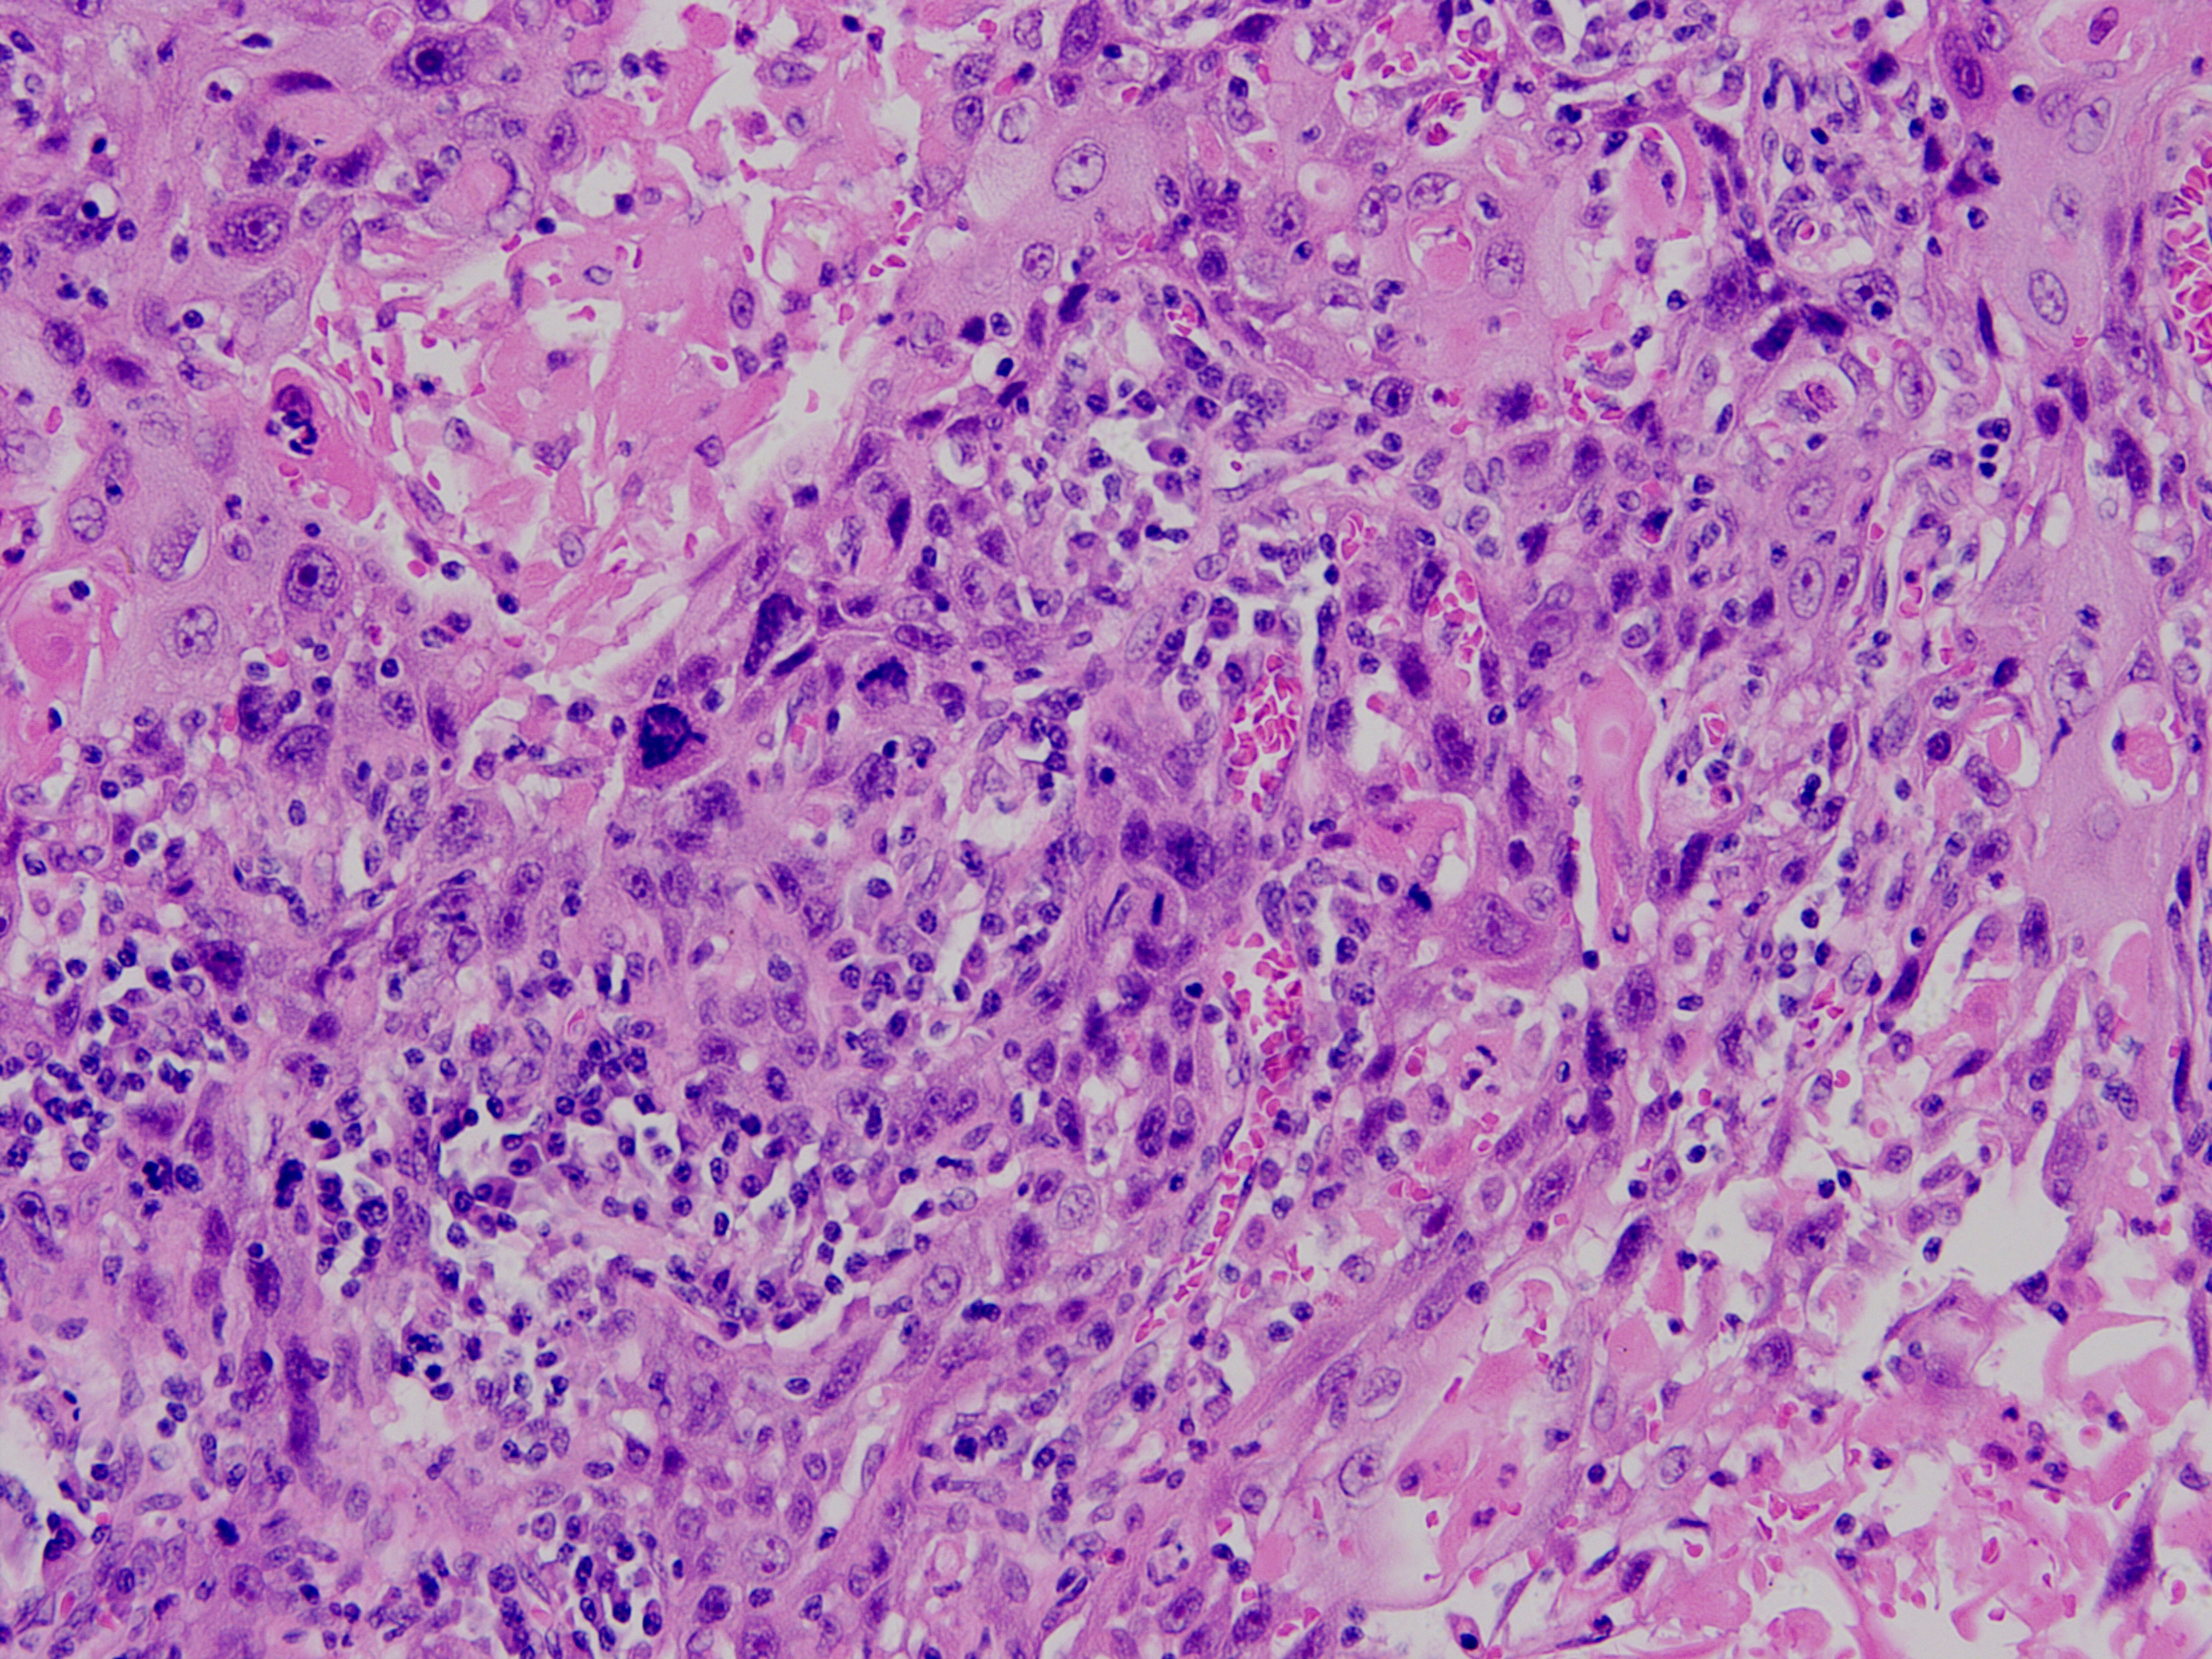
View 1: total magnification 200×.
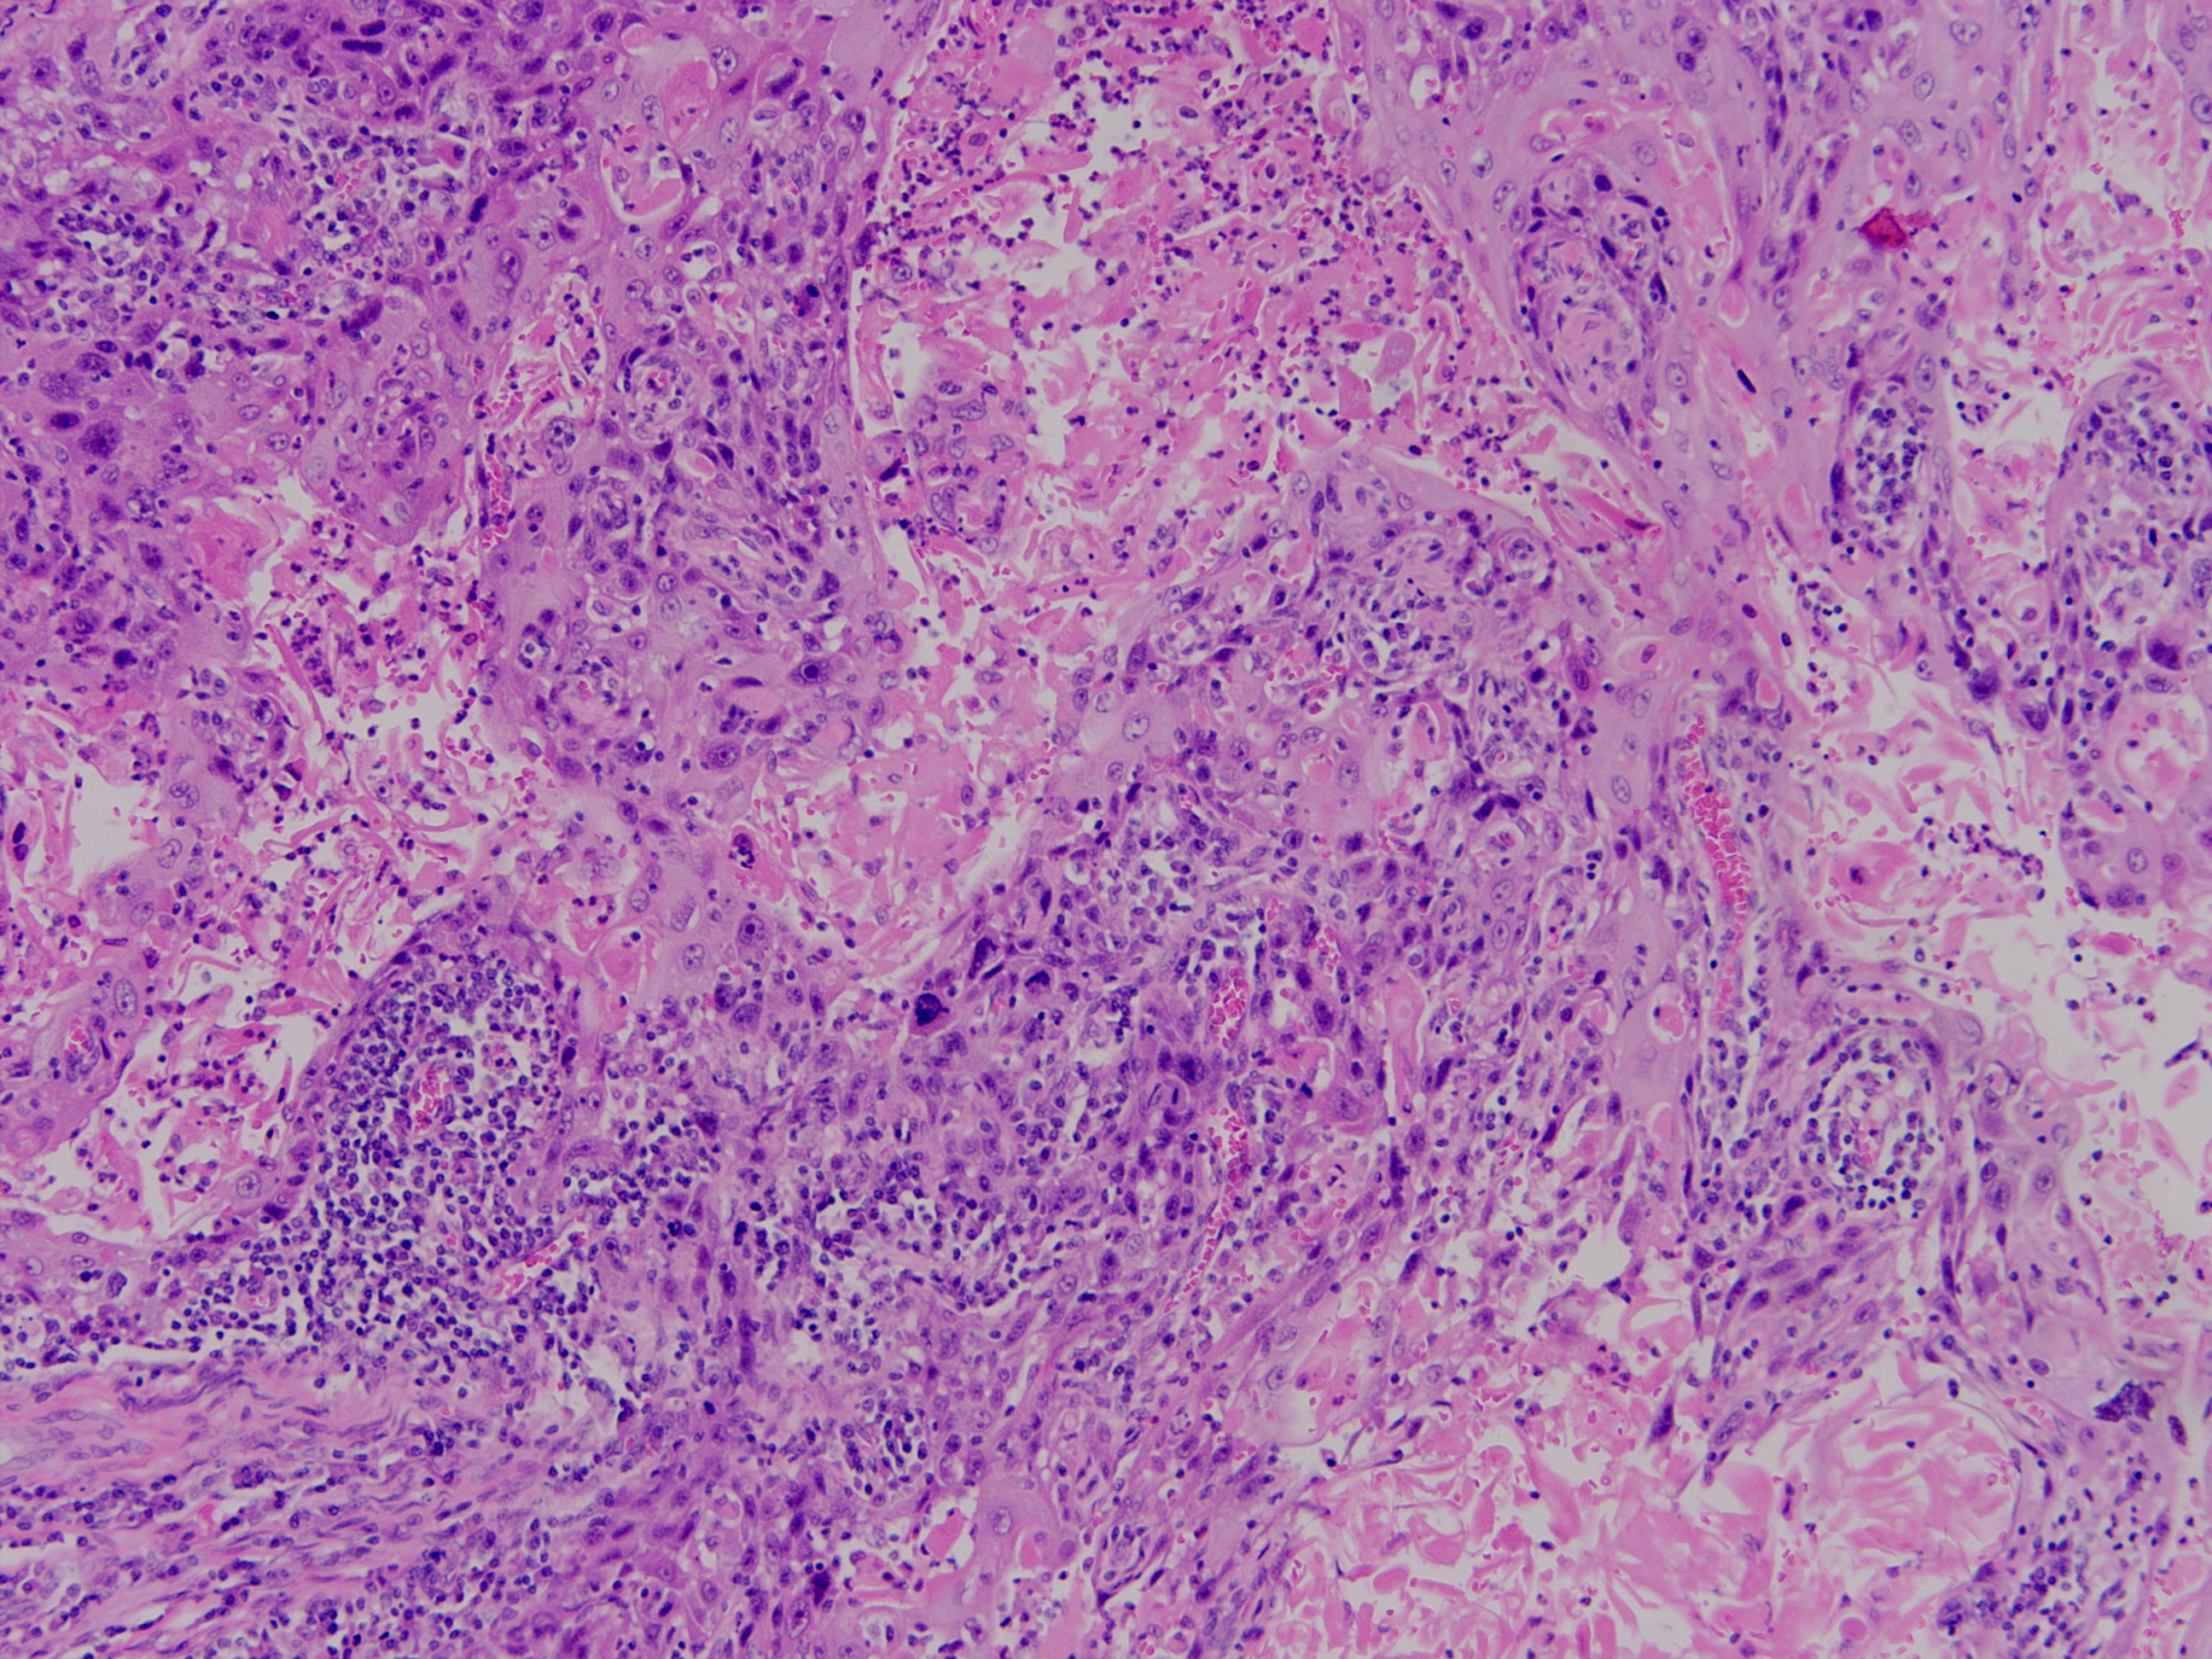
View 2: total magnification 100×.
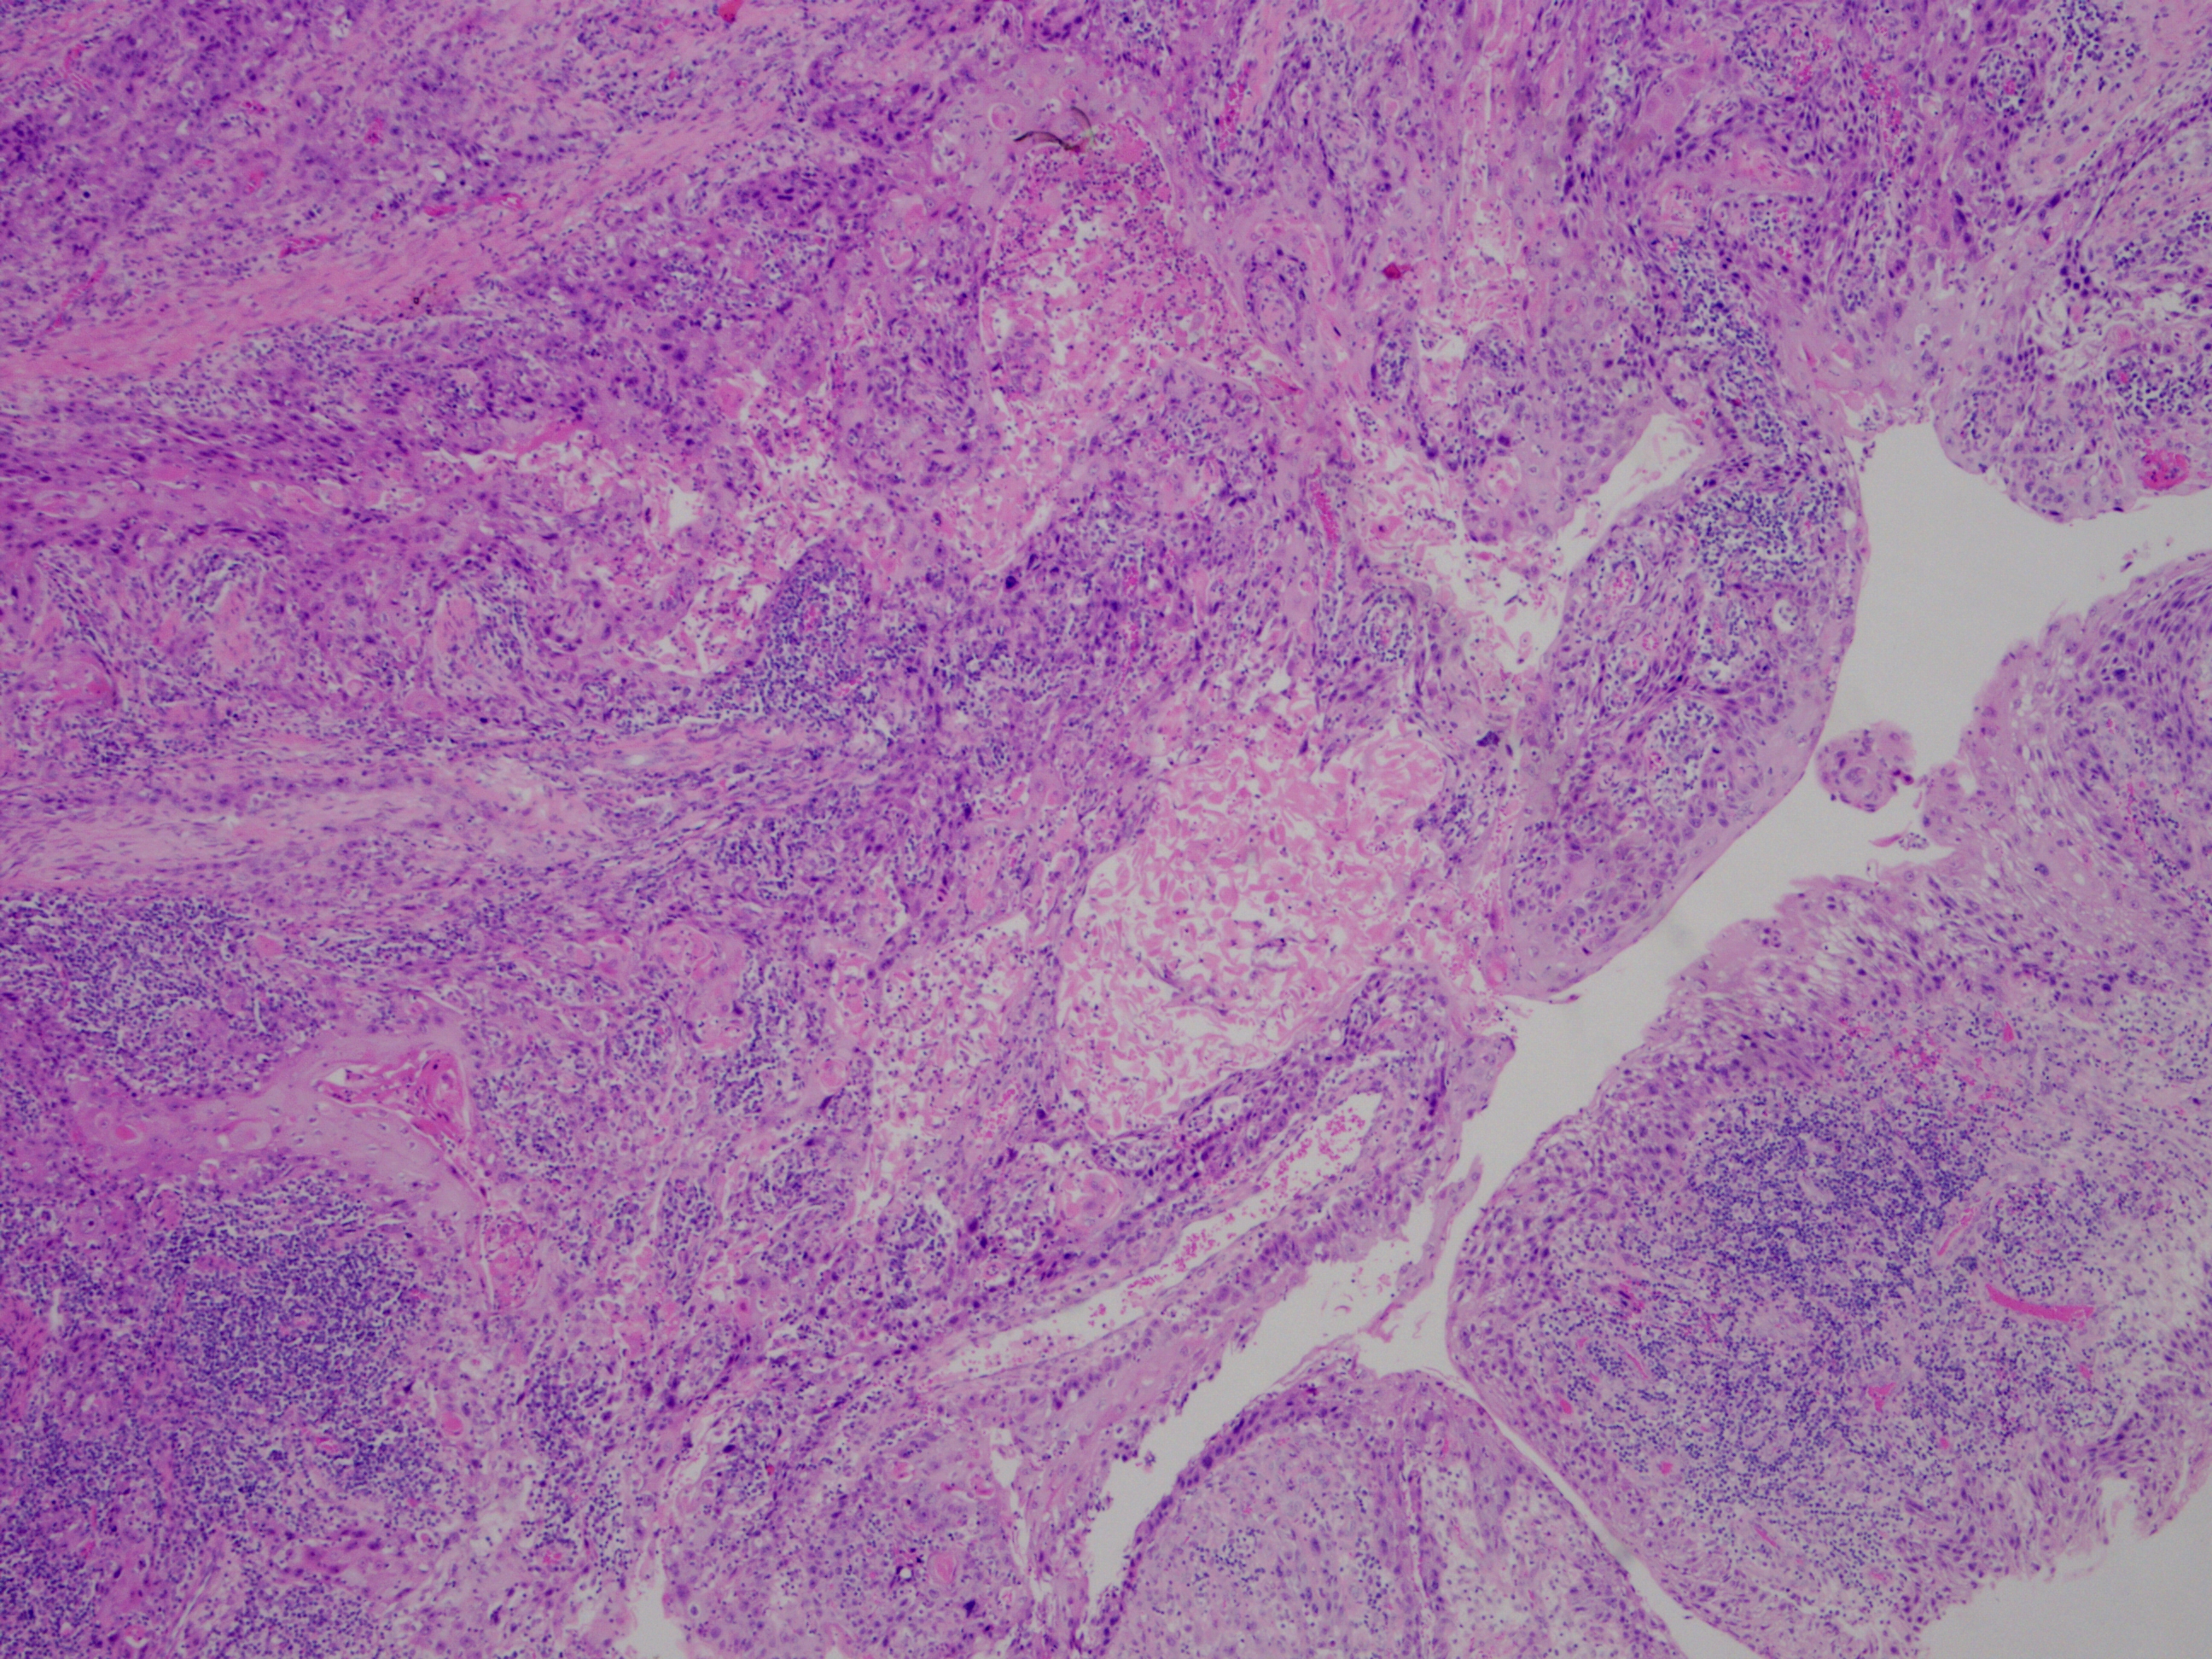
View 3: total magnification 40×.
Paraffin section from the gingiva or jaw, H&E: three views of one area from the central part of the tumor.
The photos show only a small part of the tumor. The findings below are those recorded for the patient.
{
  "diagnosis": "oral squamous cell carcinoma",
  "differentiation": "moderately differentiated",
  "recorded_in_chart": {
    "vascular_invasion": false,
    "perineural_invasion": false,
    "lymph_node_metastasis": false,
    "surgical_margin": "clear of tumor"
  }
}